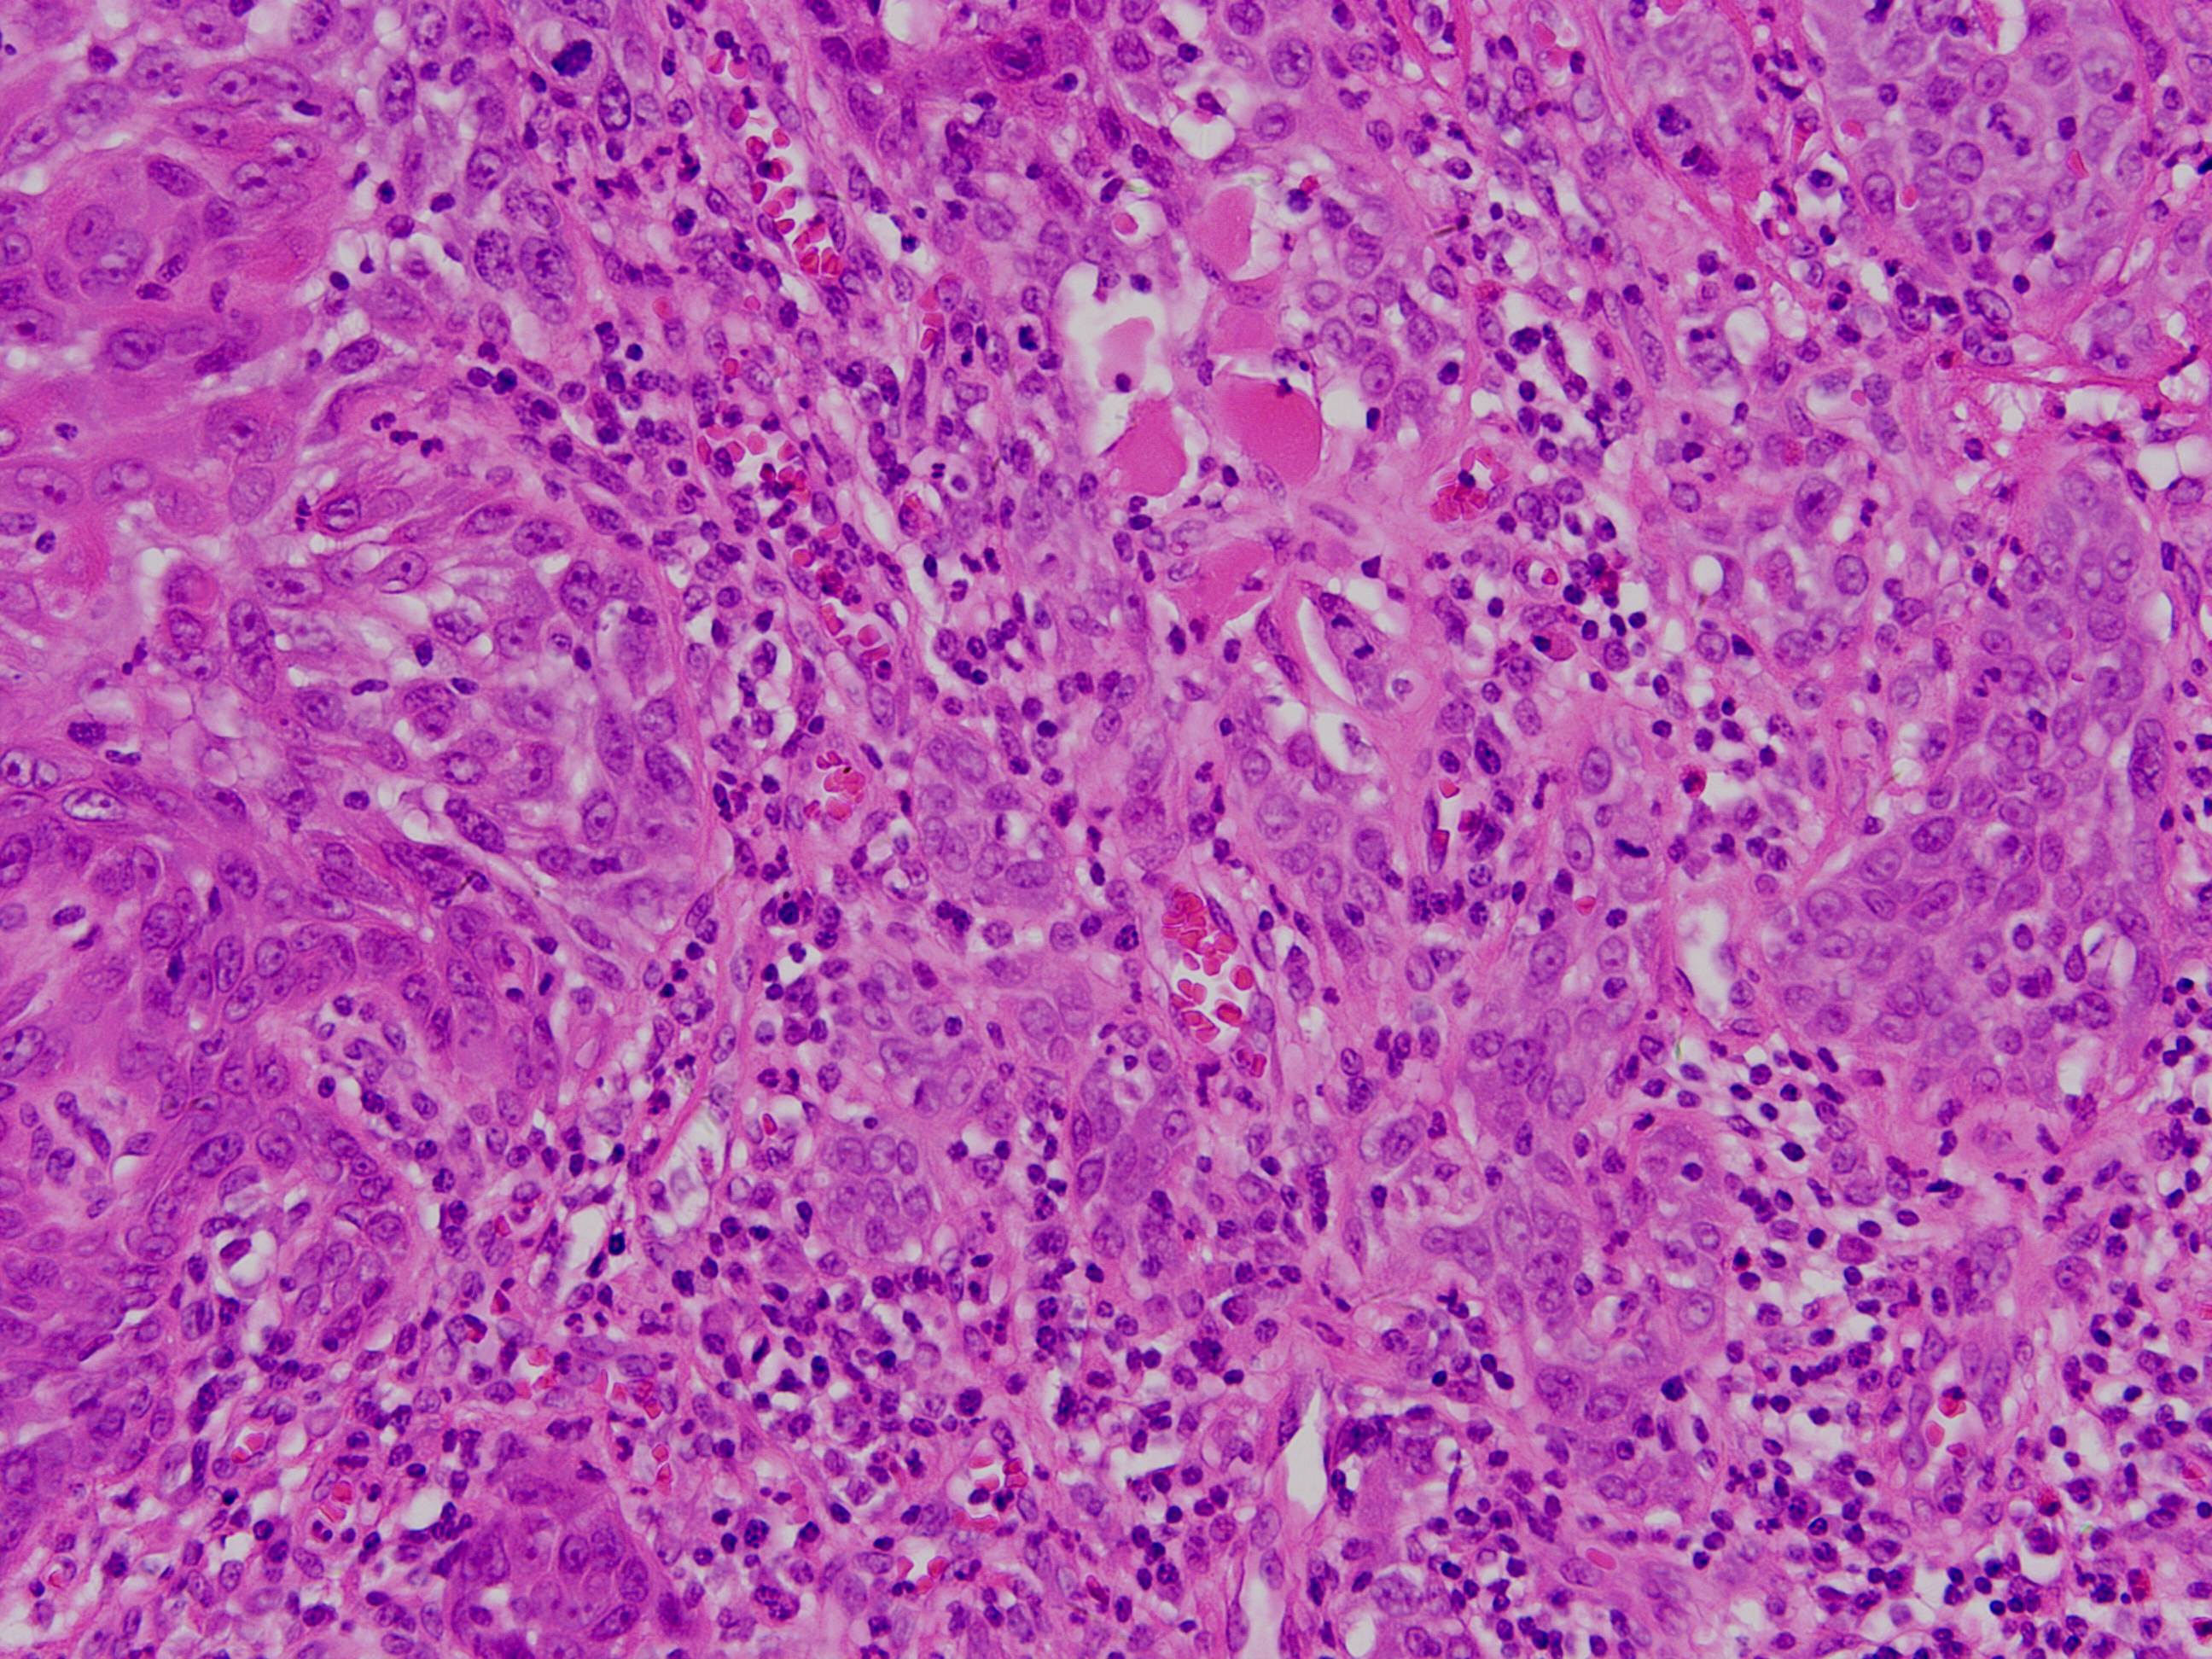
Figure 1. H&E, 20× objective.
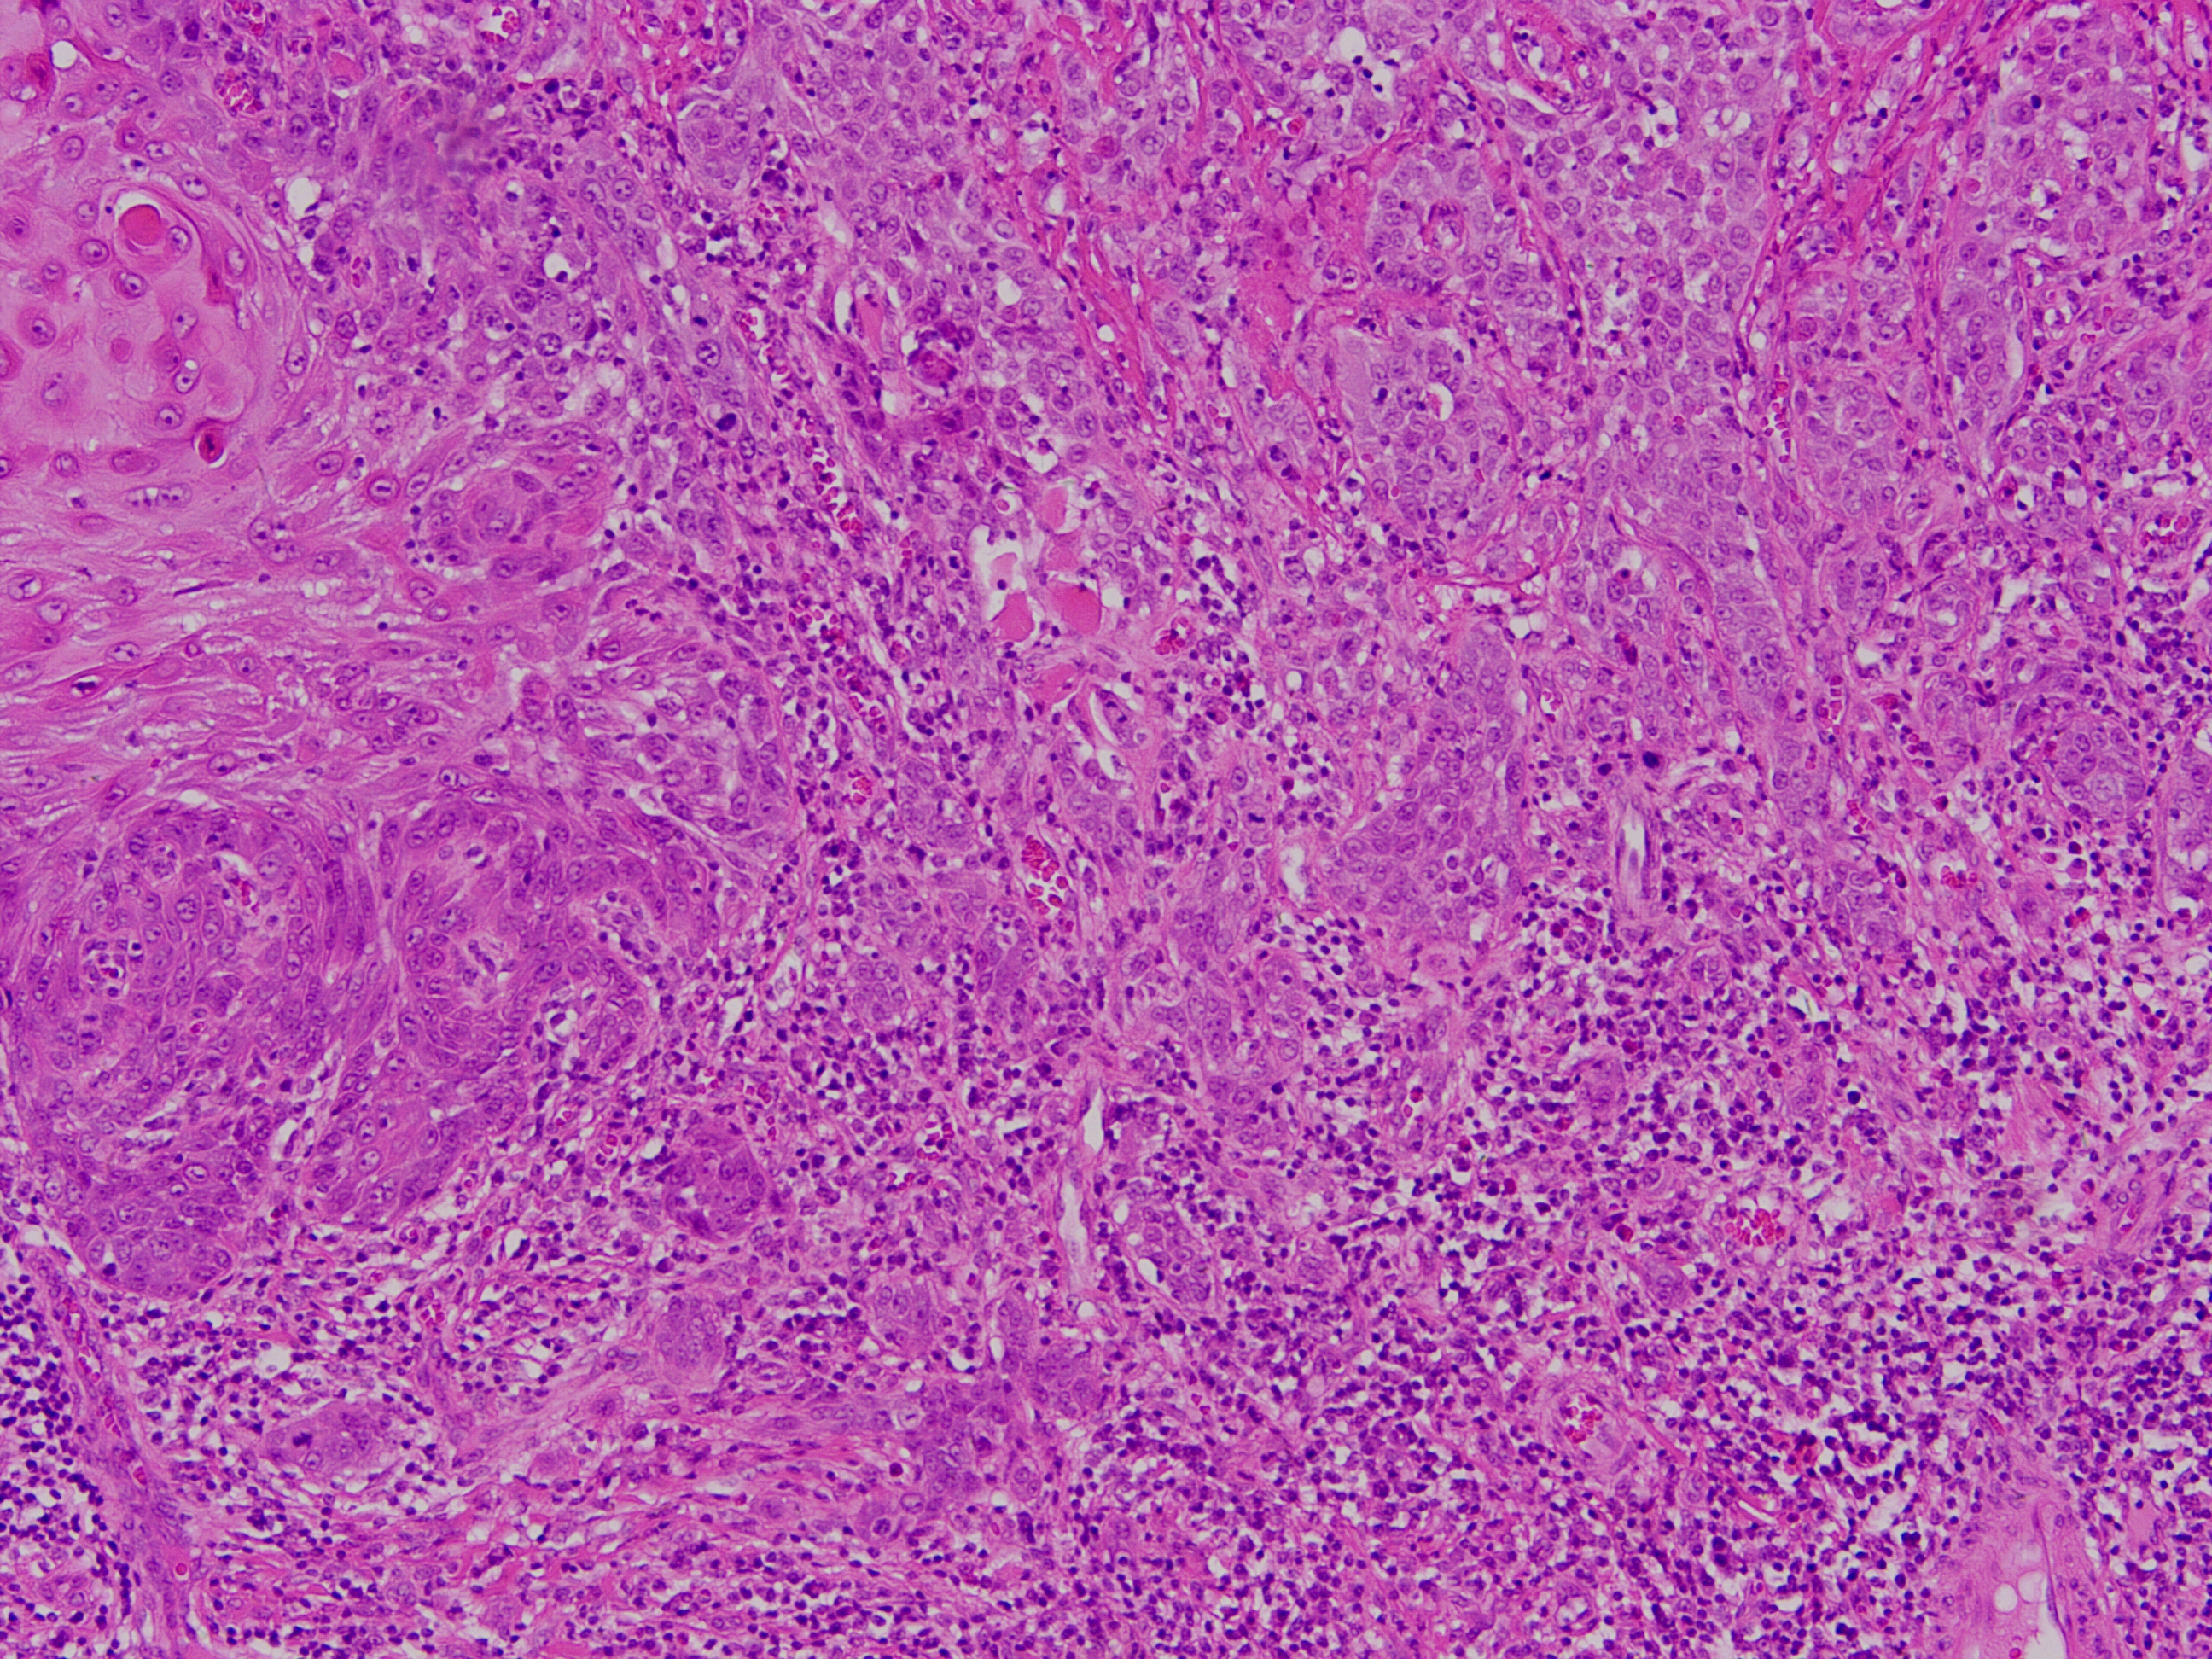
Figure 2. H&E, 10× objective.
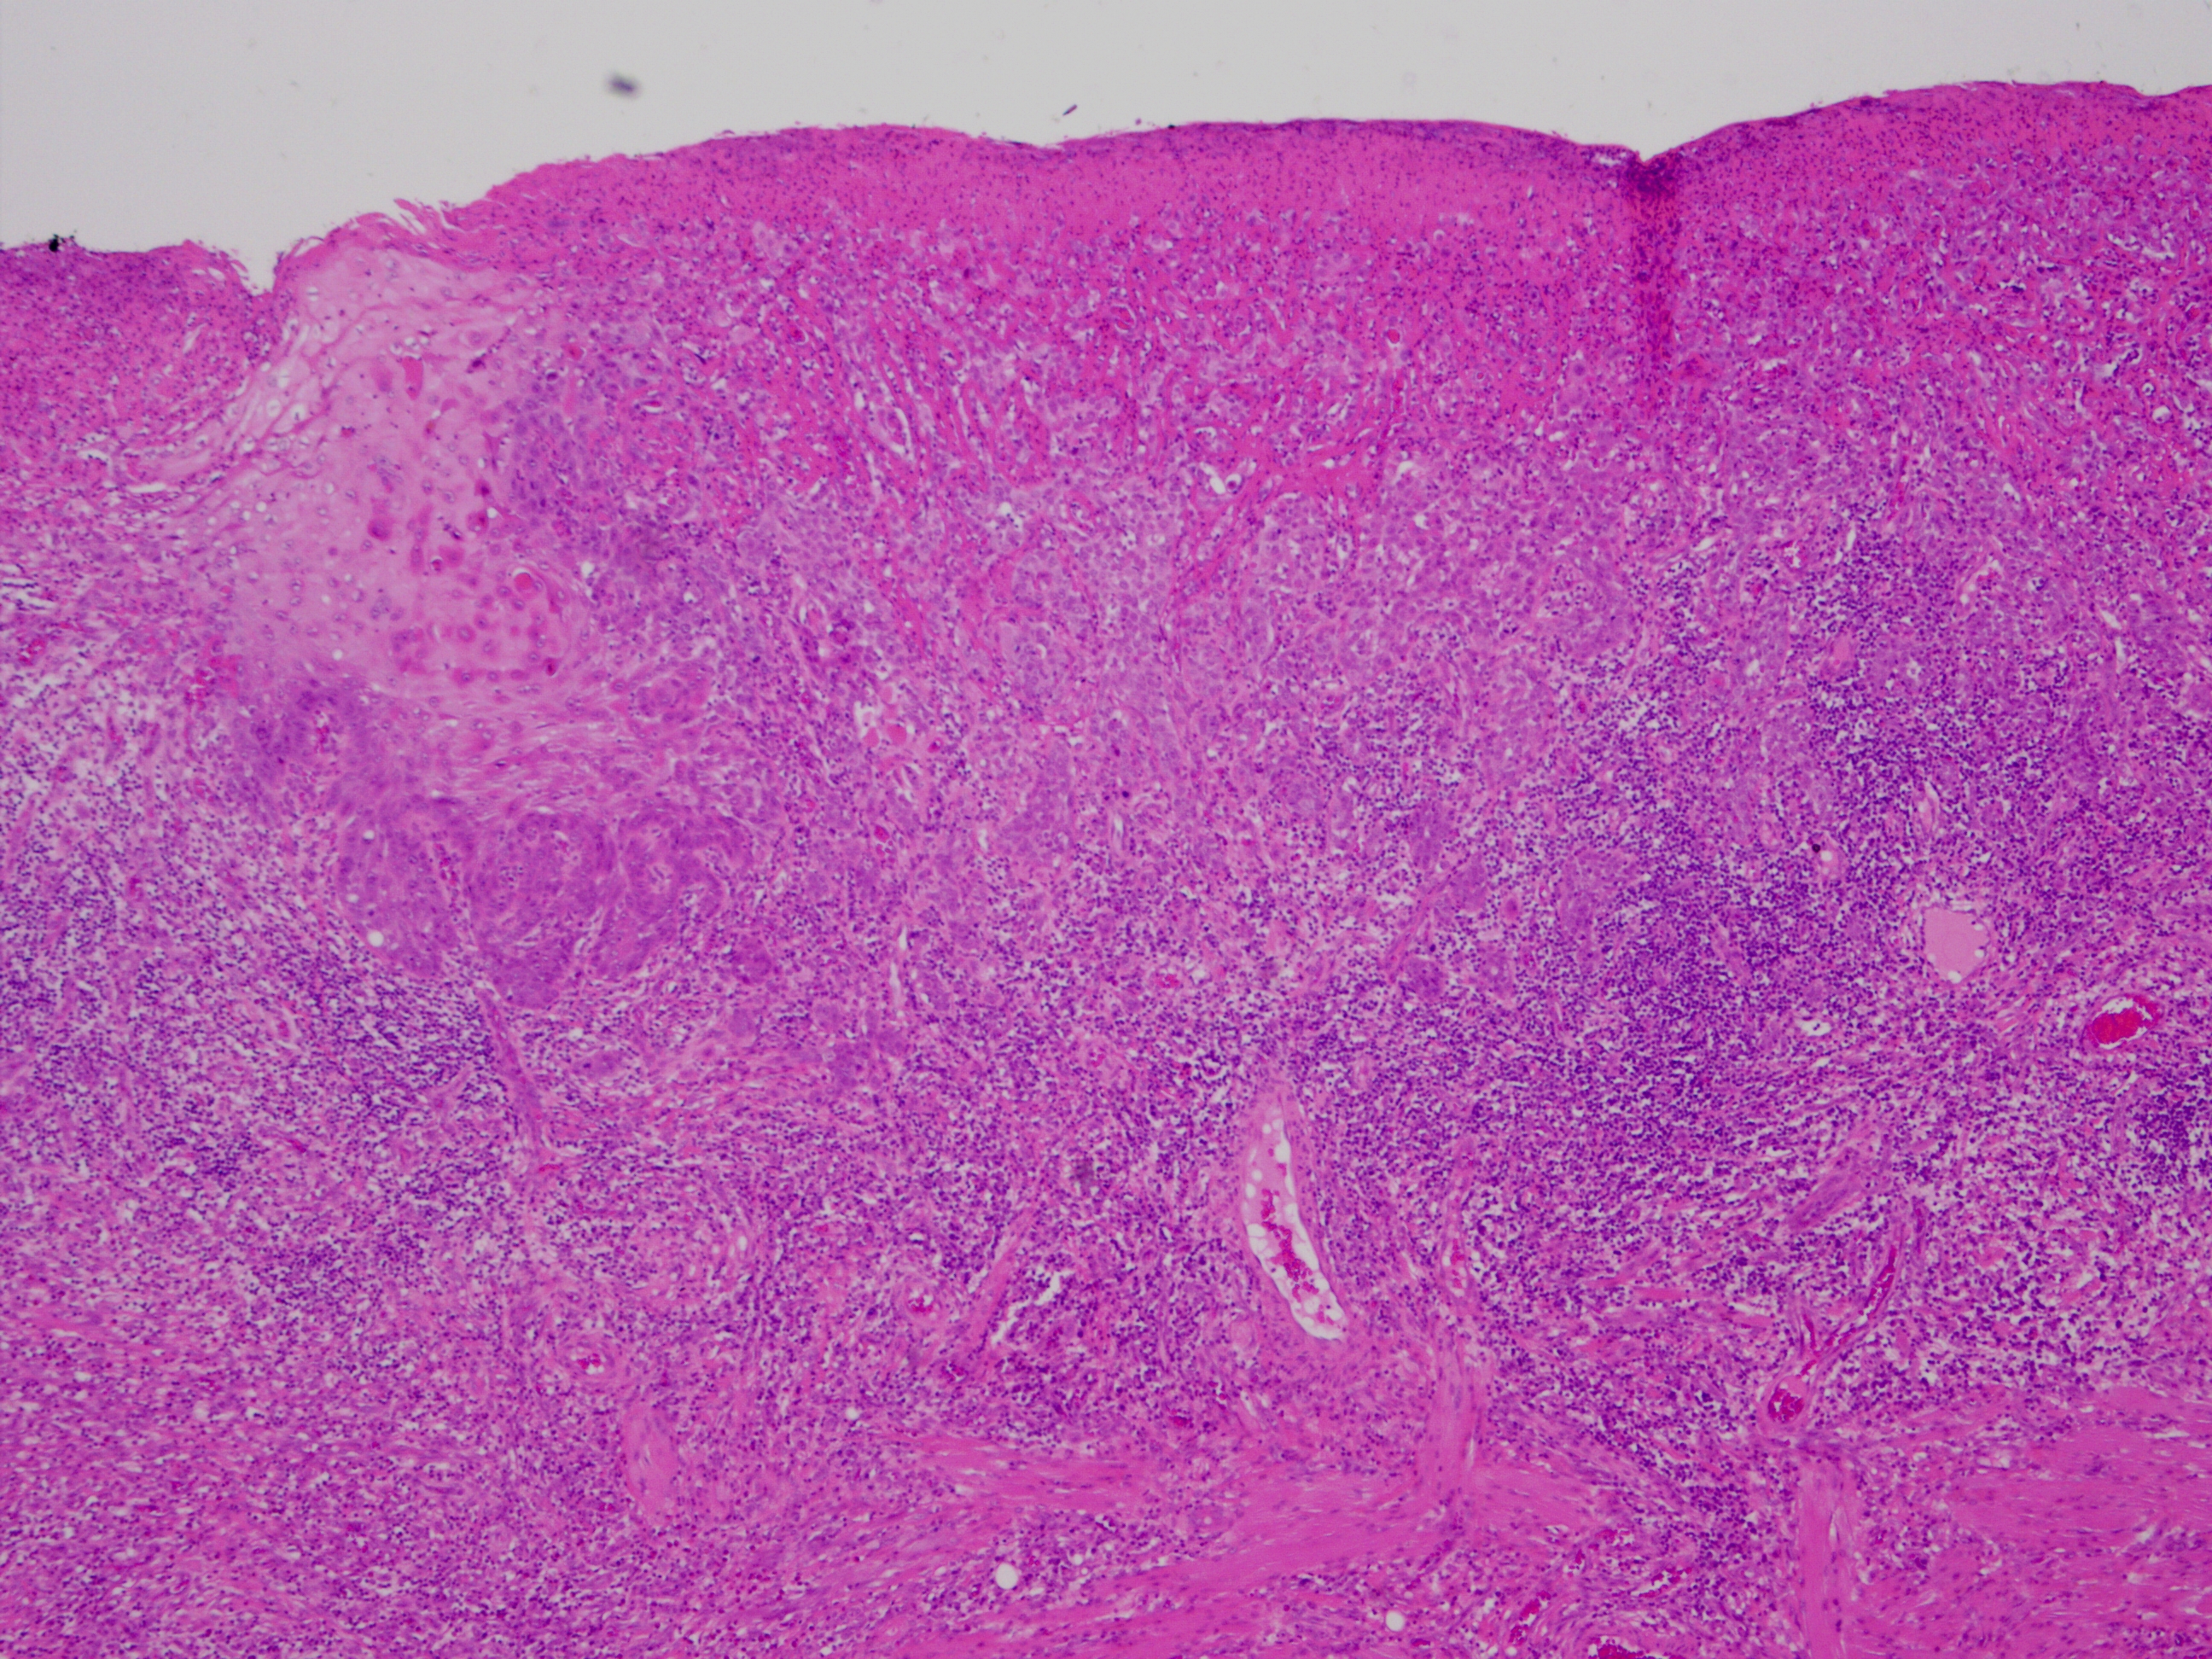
Figure 3. H&E, 4× objective.
Paraffin section from the tongue, H&E: three views of one area from the tumor.
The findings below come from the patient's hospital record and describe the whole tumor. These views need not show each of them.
{
  "diagnosis": "squamous cell carcinoma",
  "differentiation": "moderately differentiated",
  "recorded_in_chart": {
    "perineural_invasion": false,
    "vascular_invasion": false,
    "lymph_node_metastasis": false,
    "surgical_margin": "clear of tumor"
  }
}